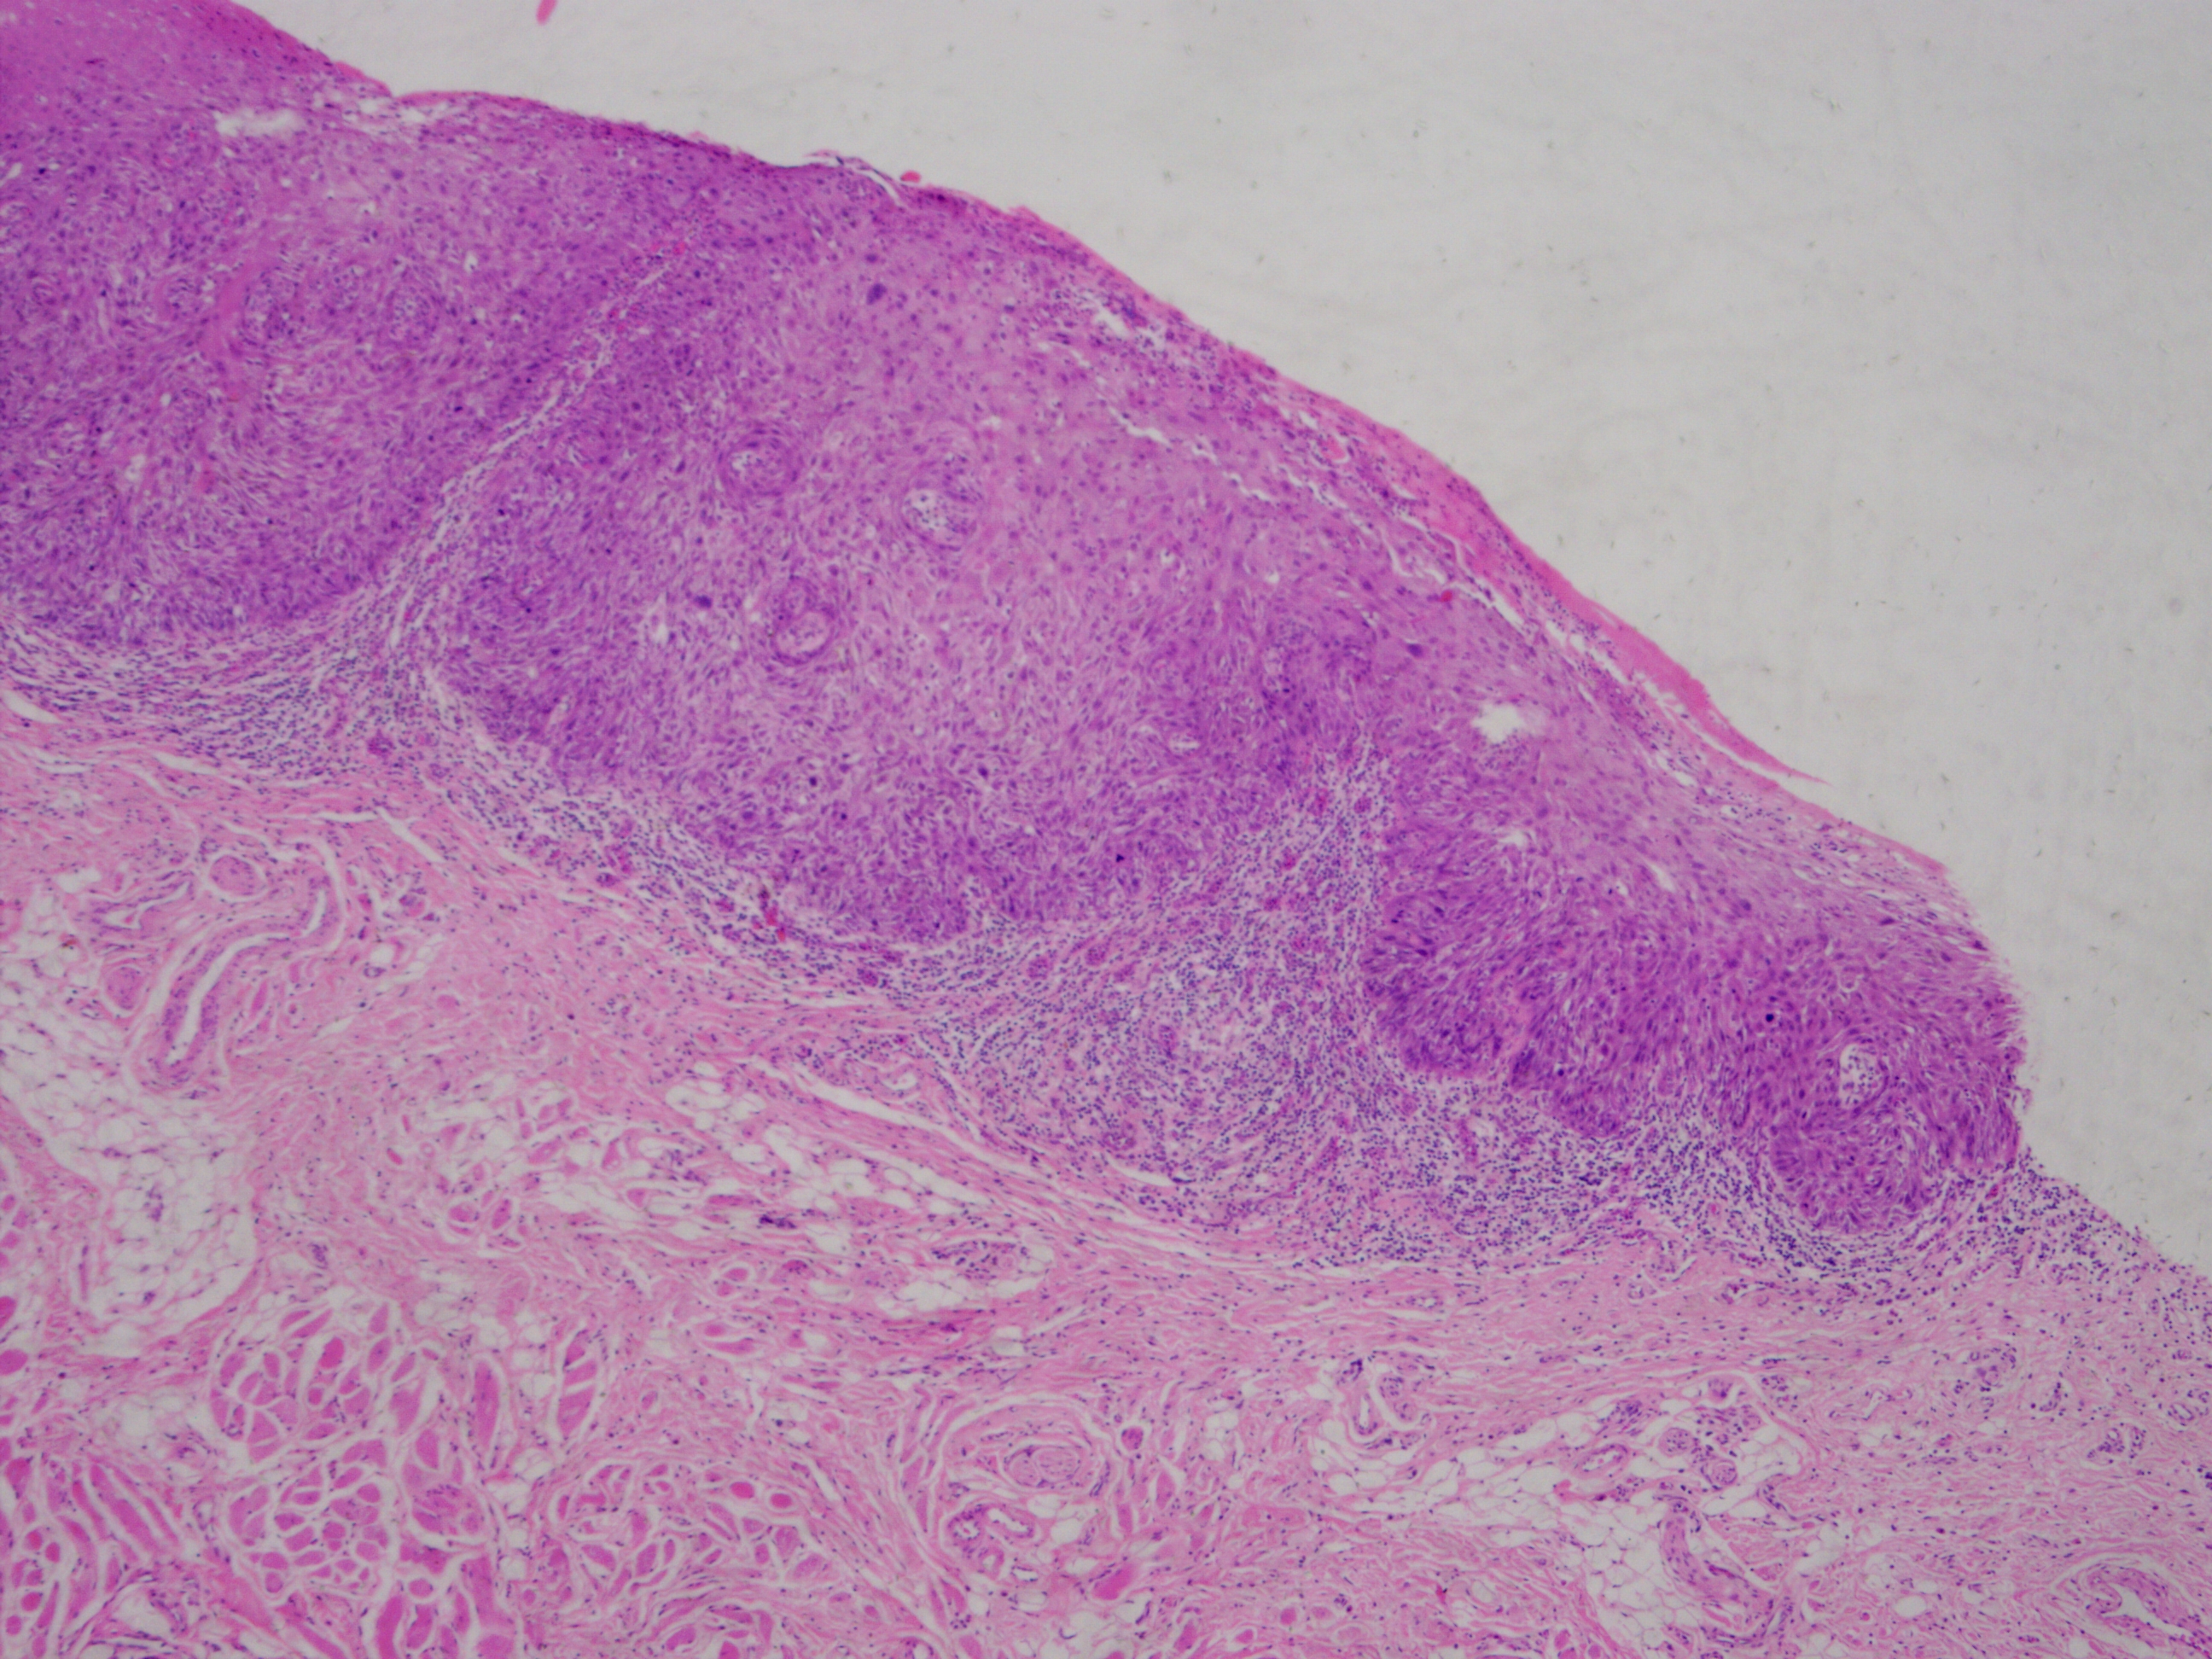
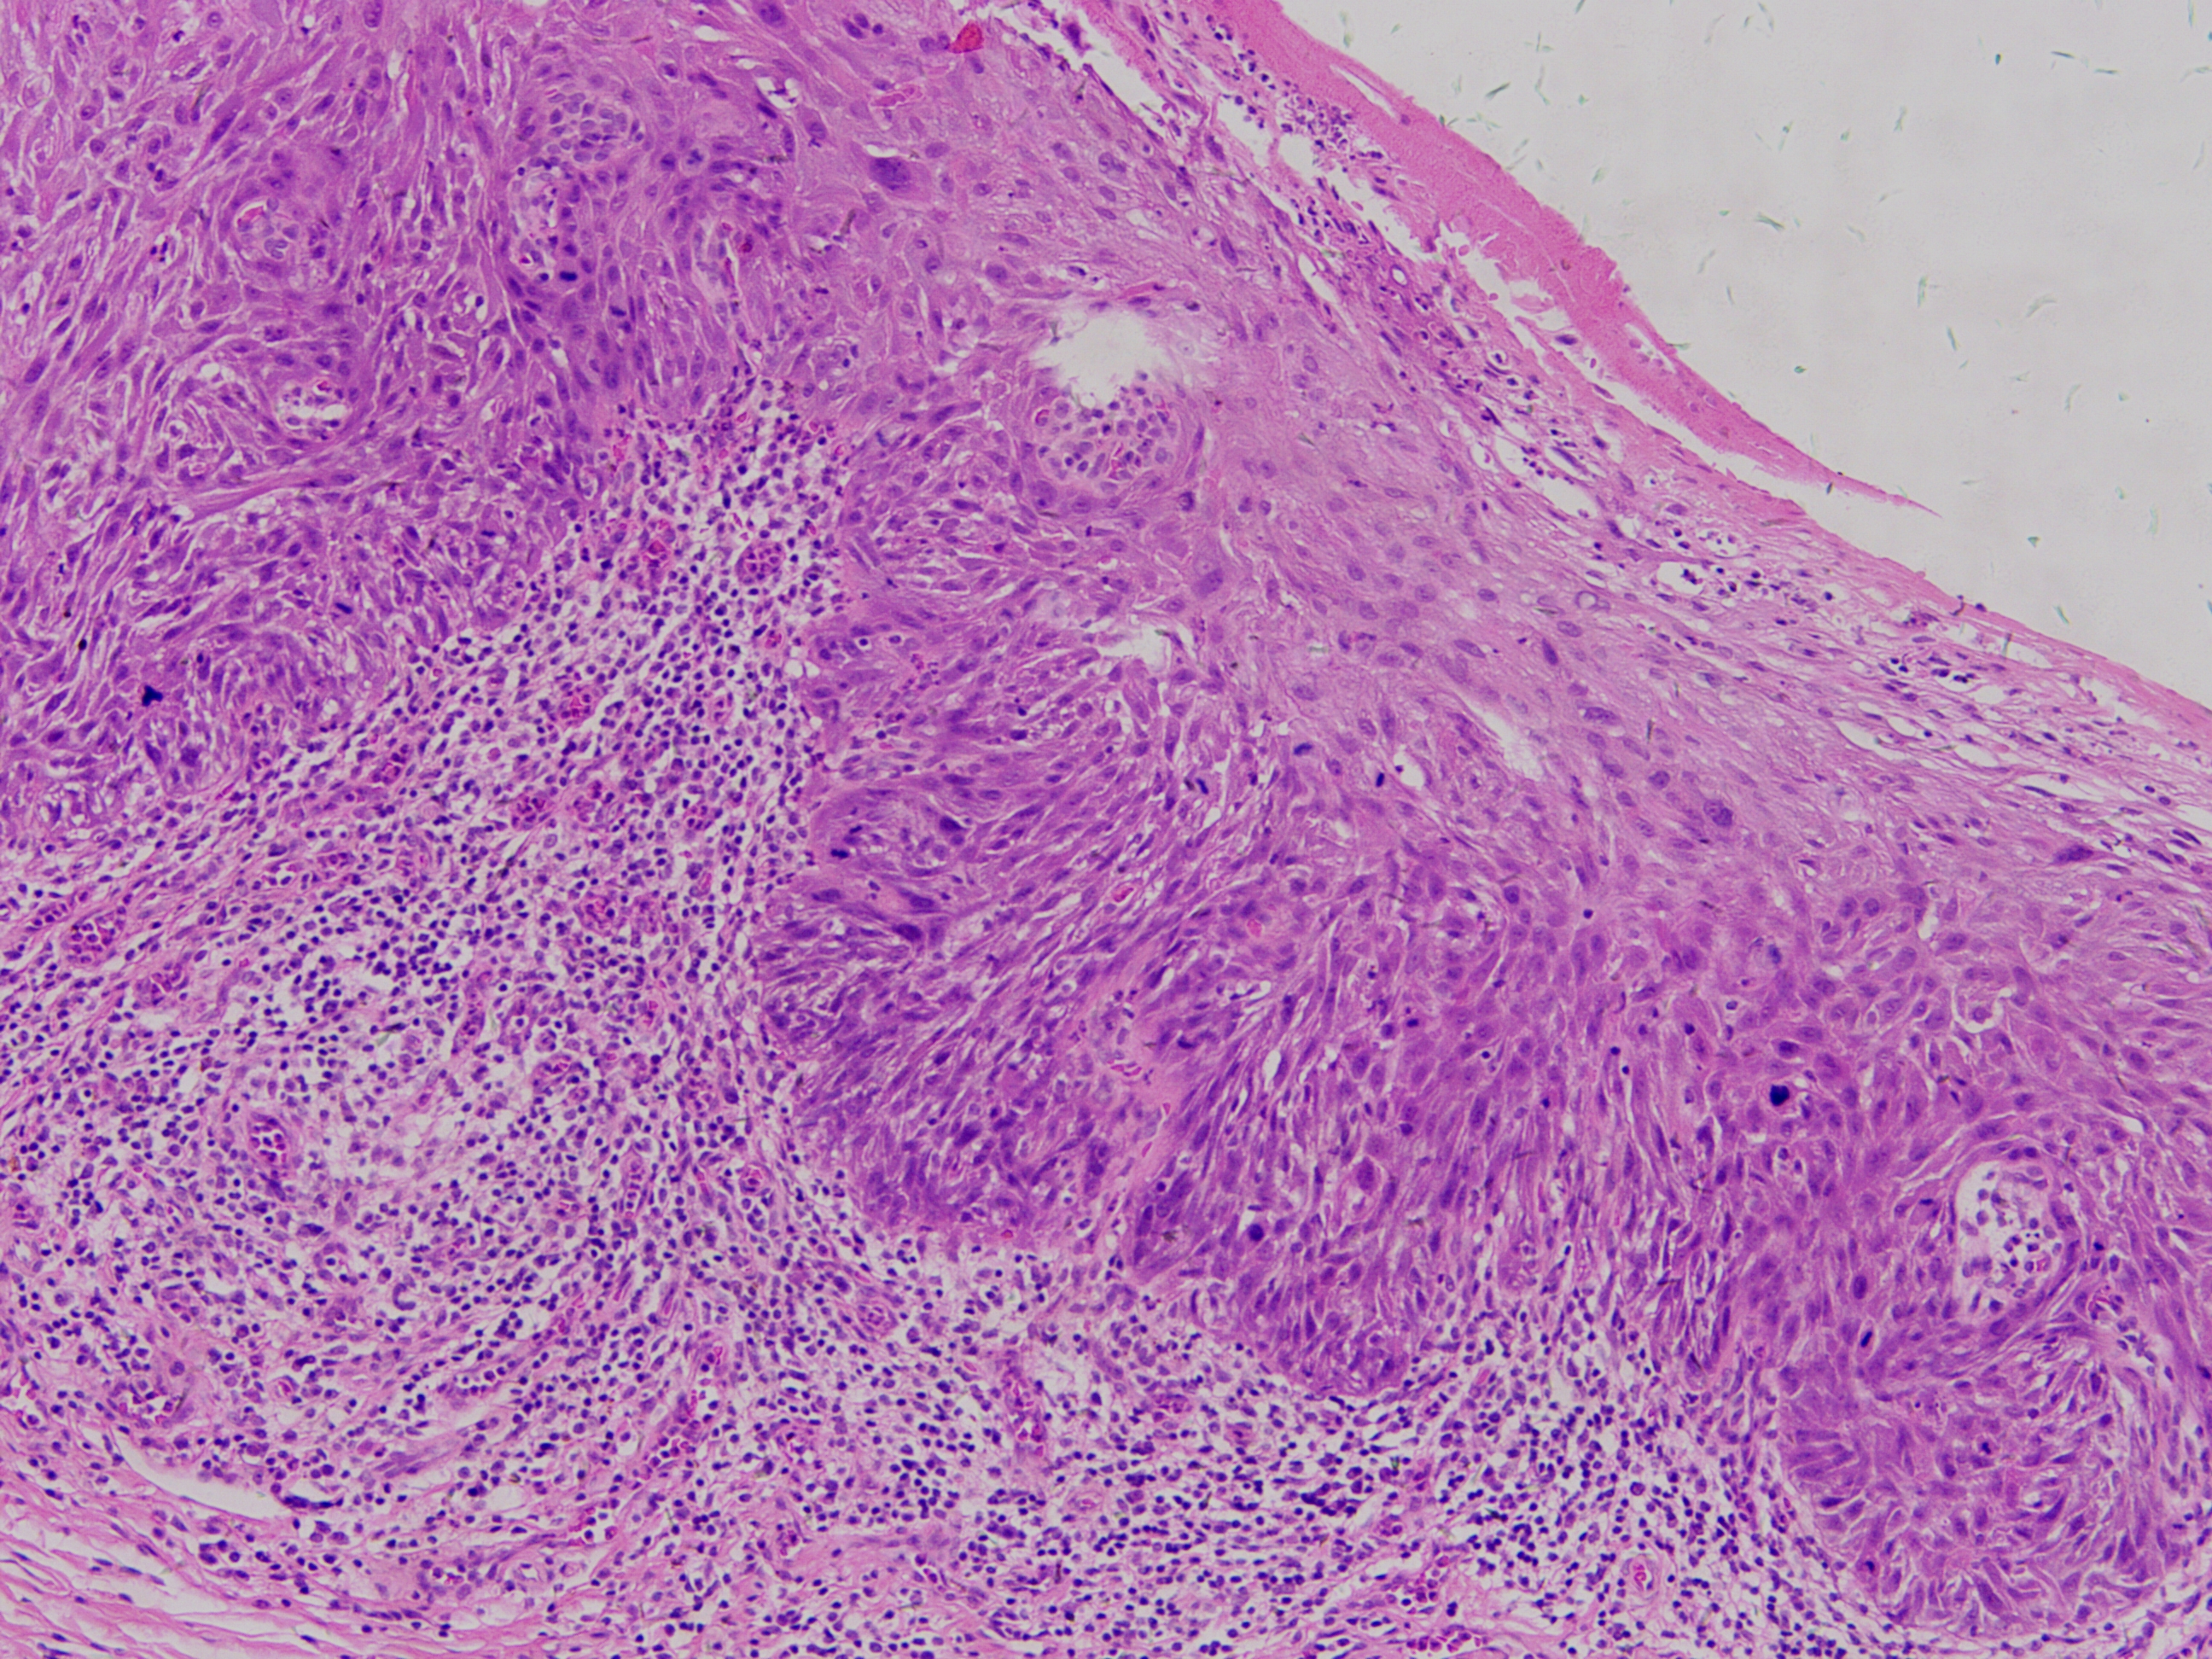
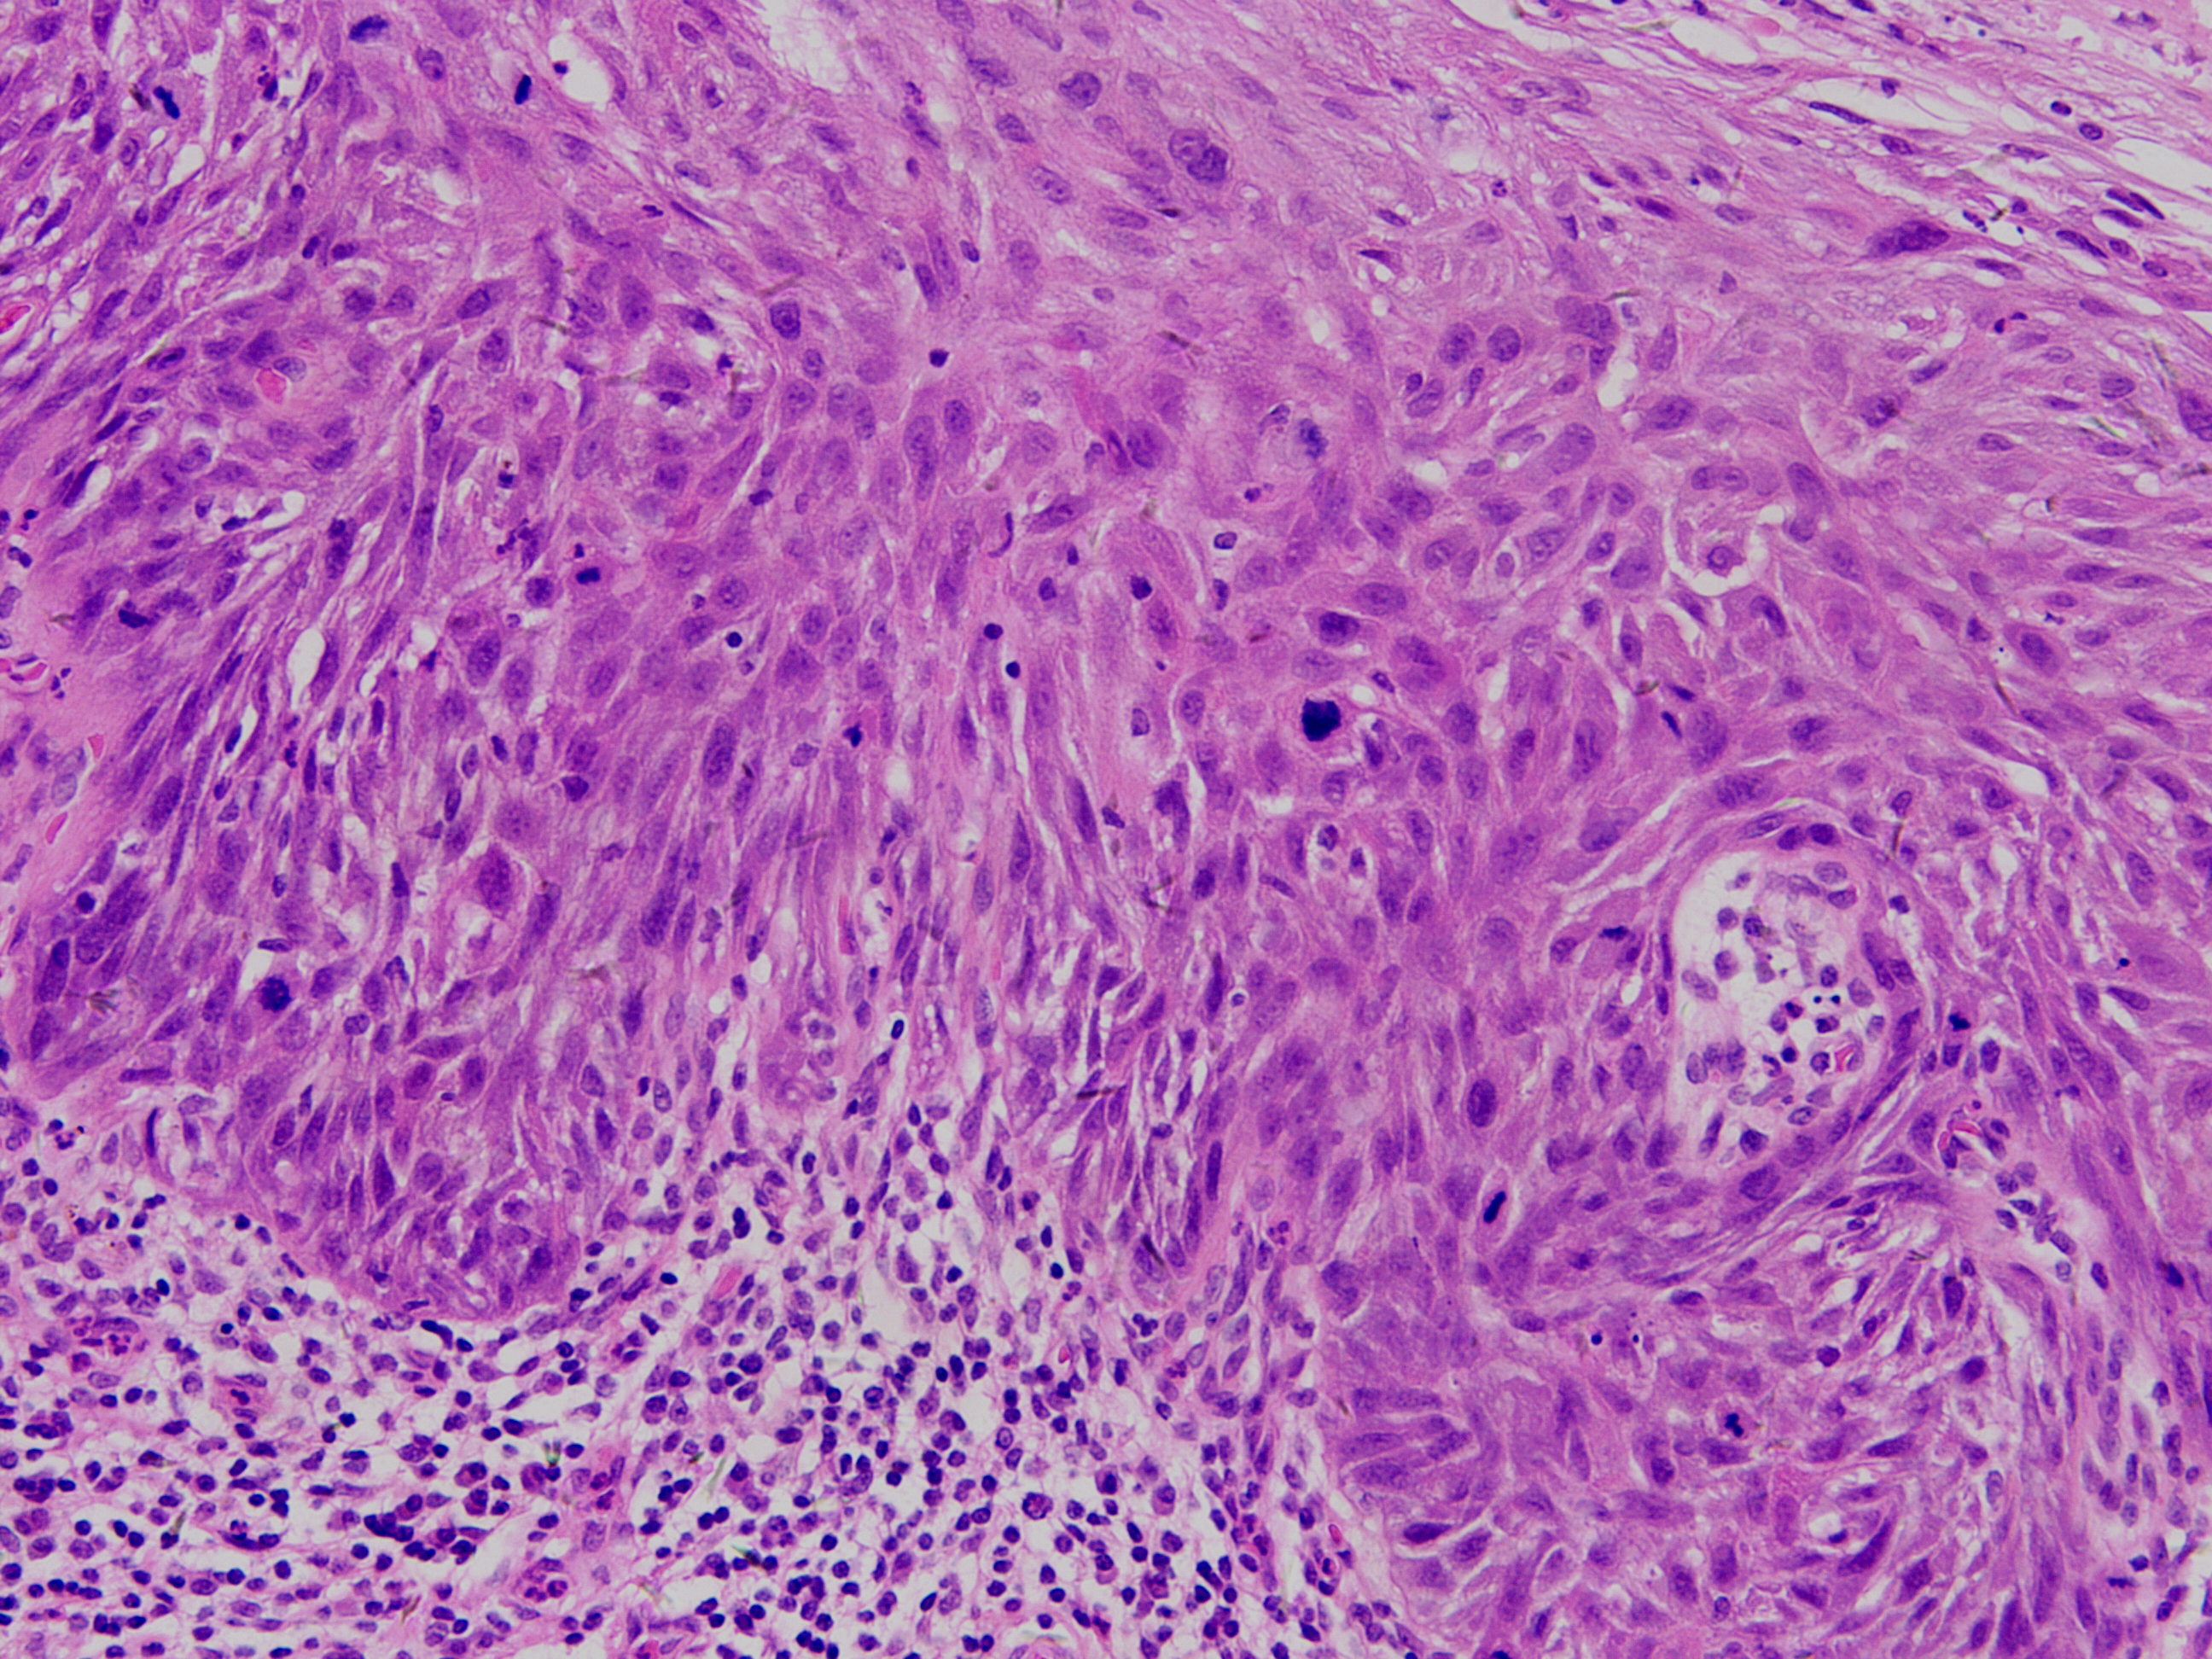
Light microscopy, hematoxylin and eosin stain, tissue from the tongue. In view is the tumor core at ×40, ×100 and ×200, in that order.
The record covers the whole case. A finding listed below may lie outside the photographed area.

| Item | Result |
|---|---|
| Diagnosis | oral squamous cell carcinoma |
| Histologic grade | moderately differentiated |
| Intravascular tumor emboli | not noted |
| Perineural invasion (PNI) | not noted |
| Metastasis to head and neck lymph nodes | not noted |
| Surgical margin | clear of tumor |